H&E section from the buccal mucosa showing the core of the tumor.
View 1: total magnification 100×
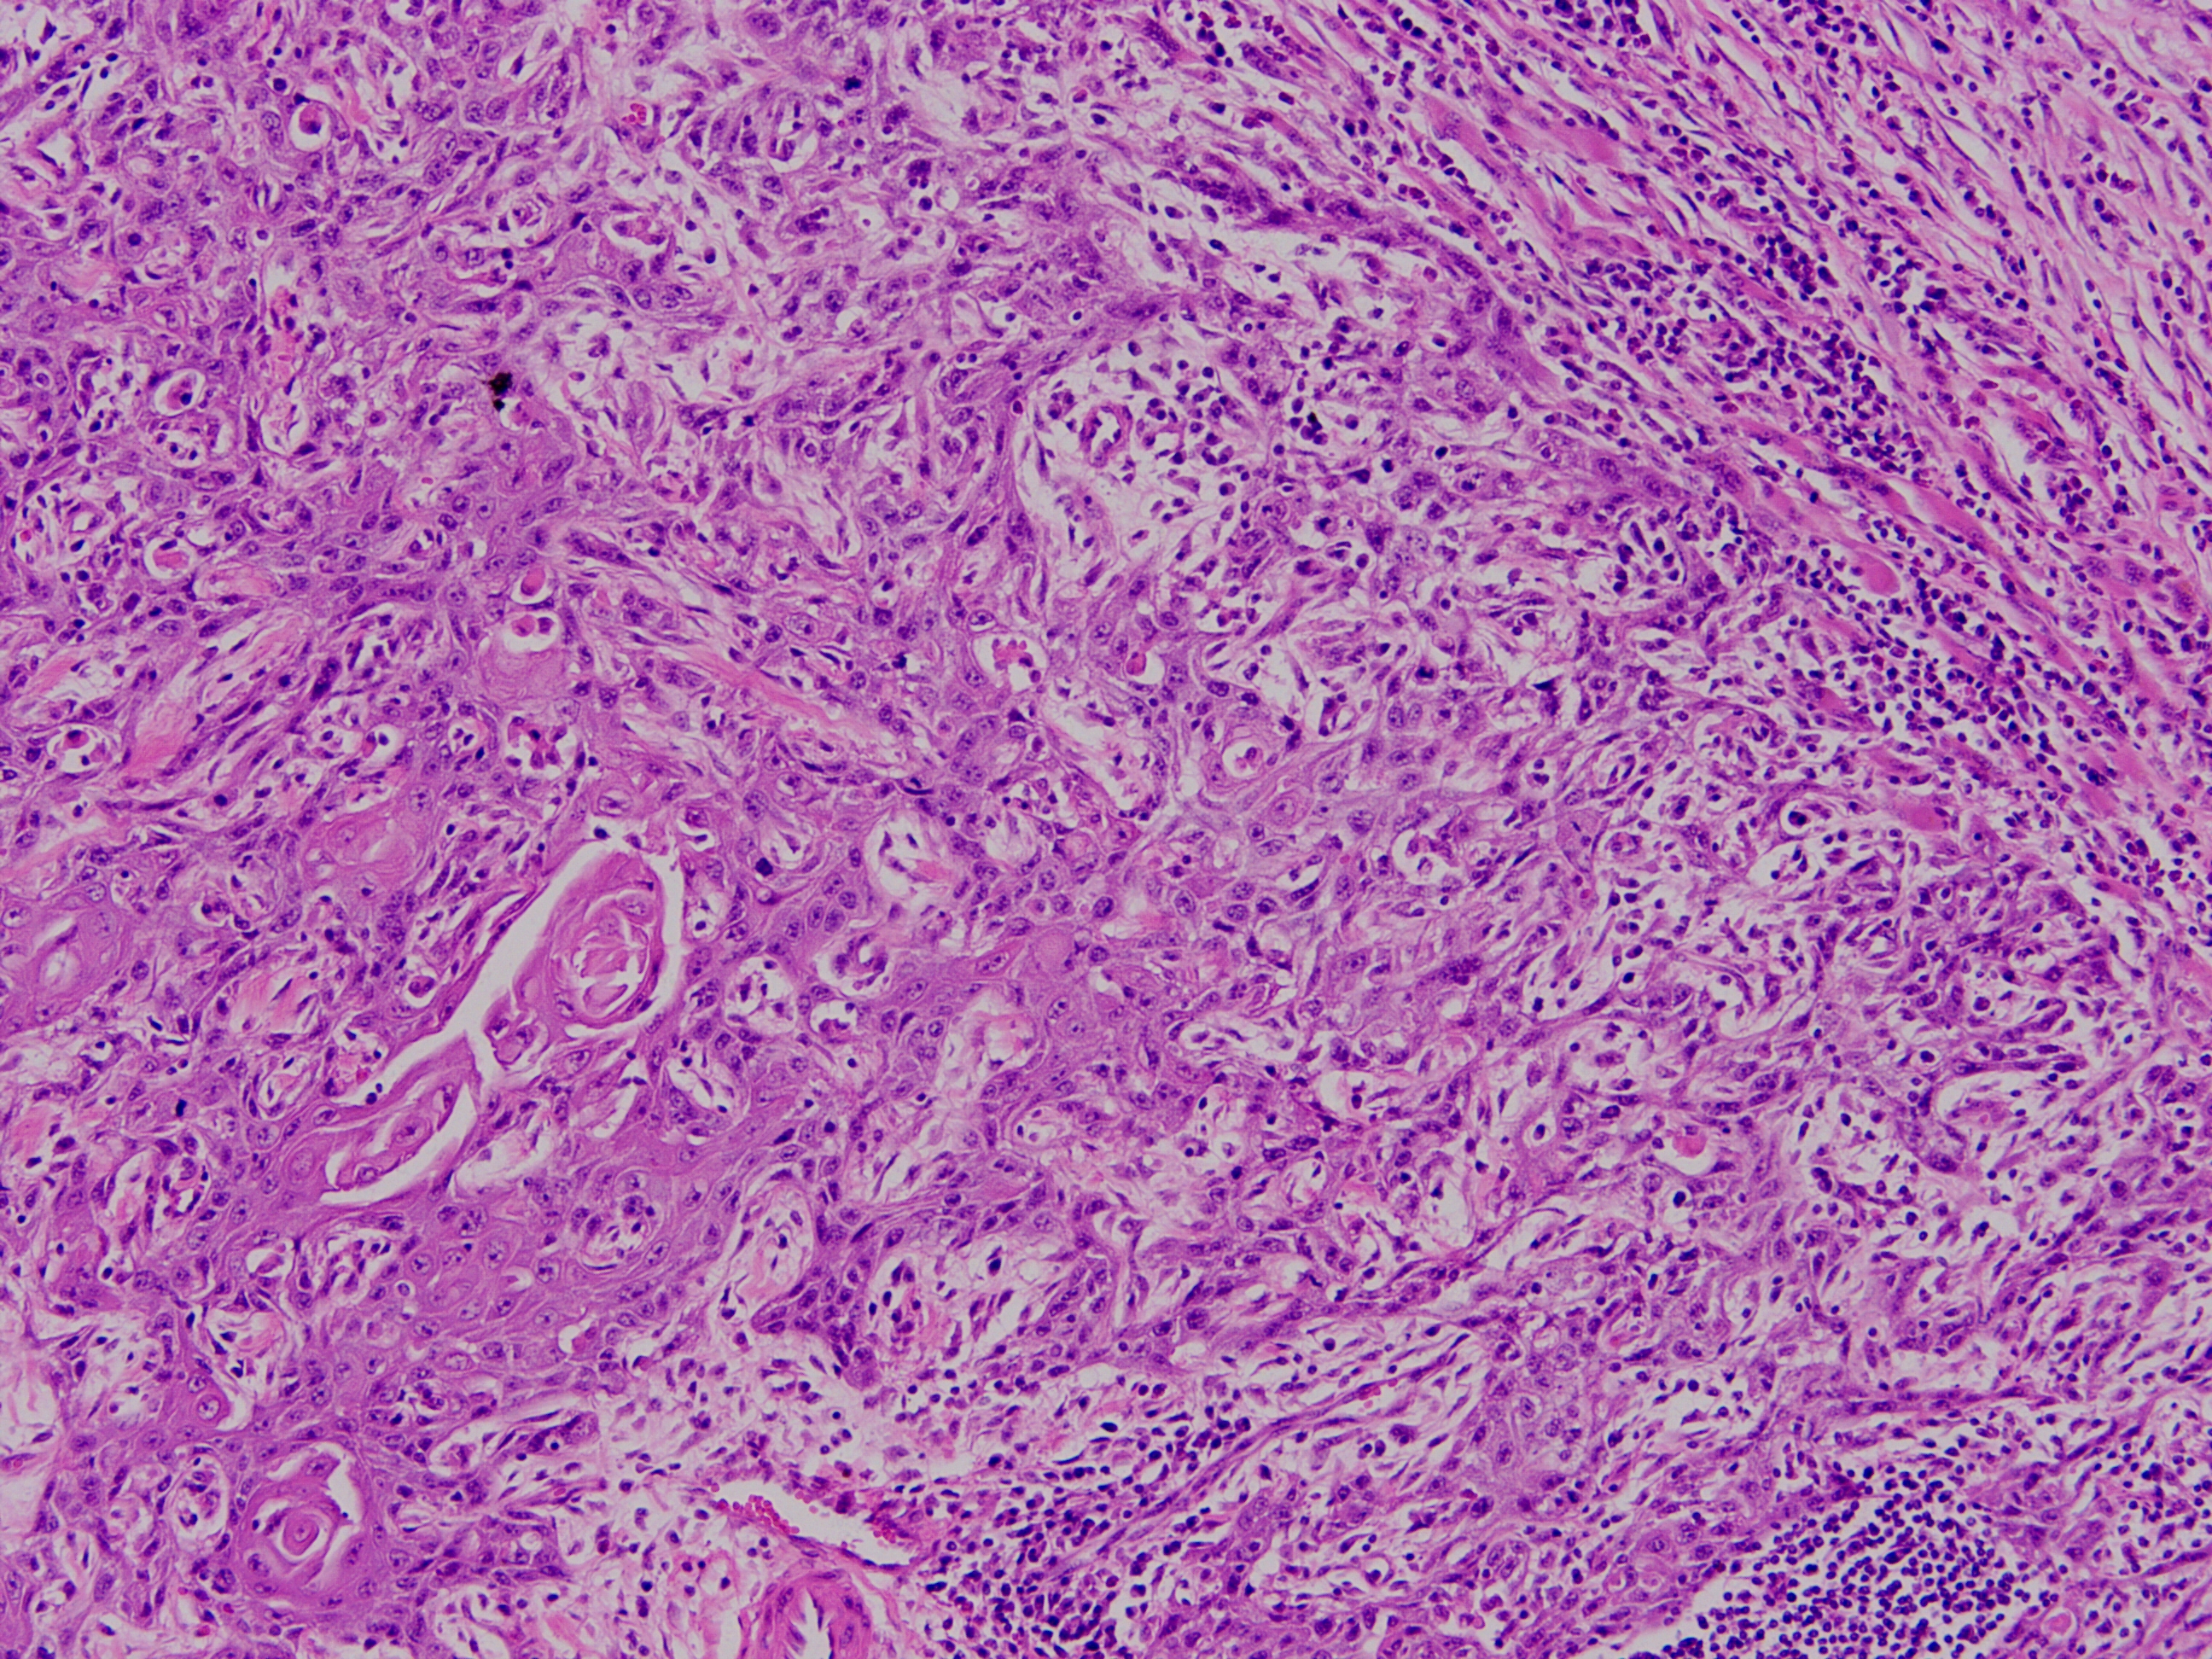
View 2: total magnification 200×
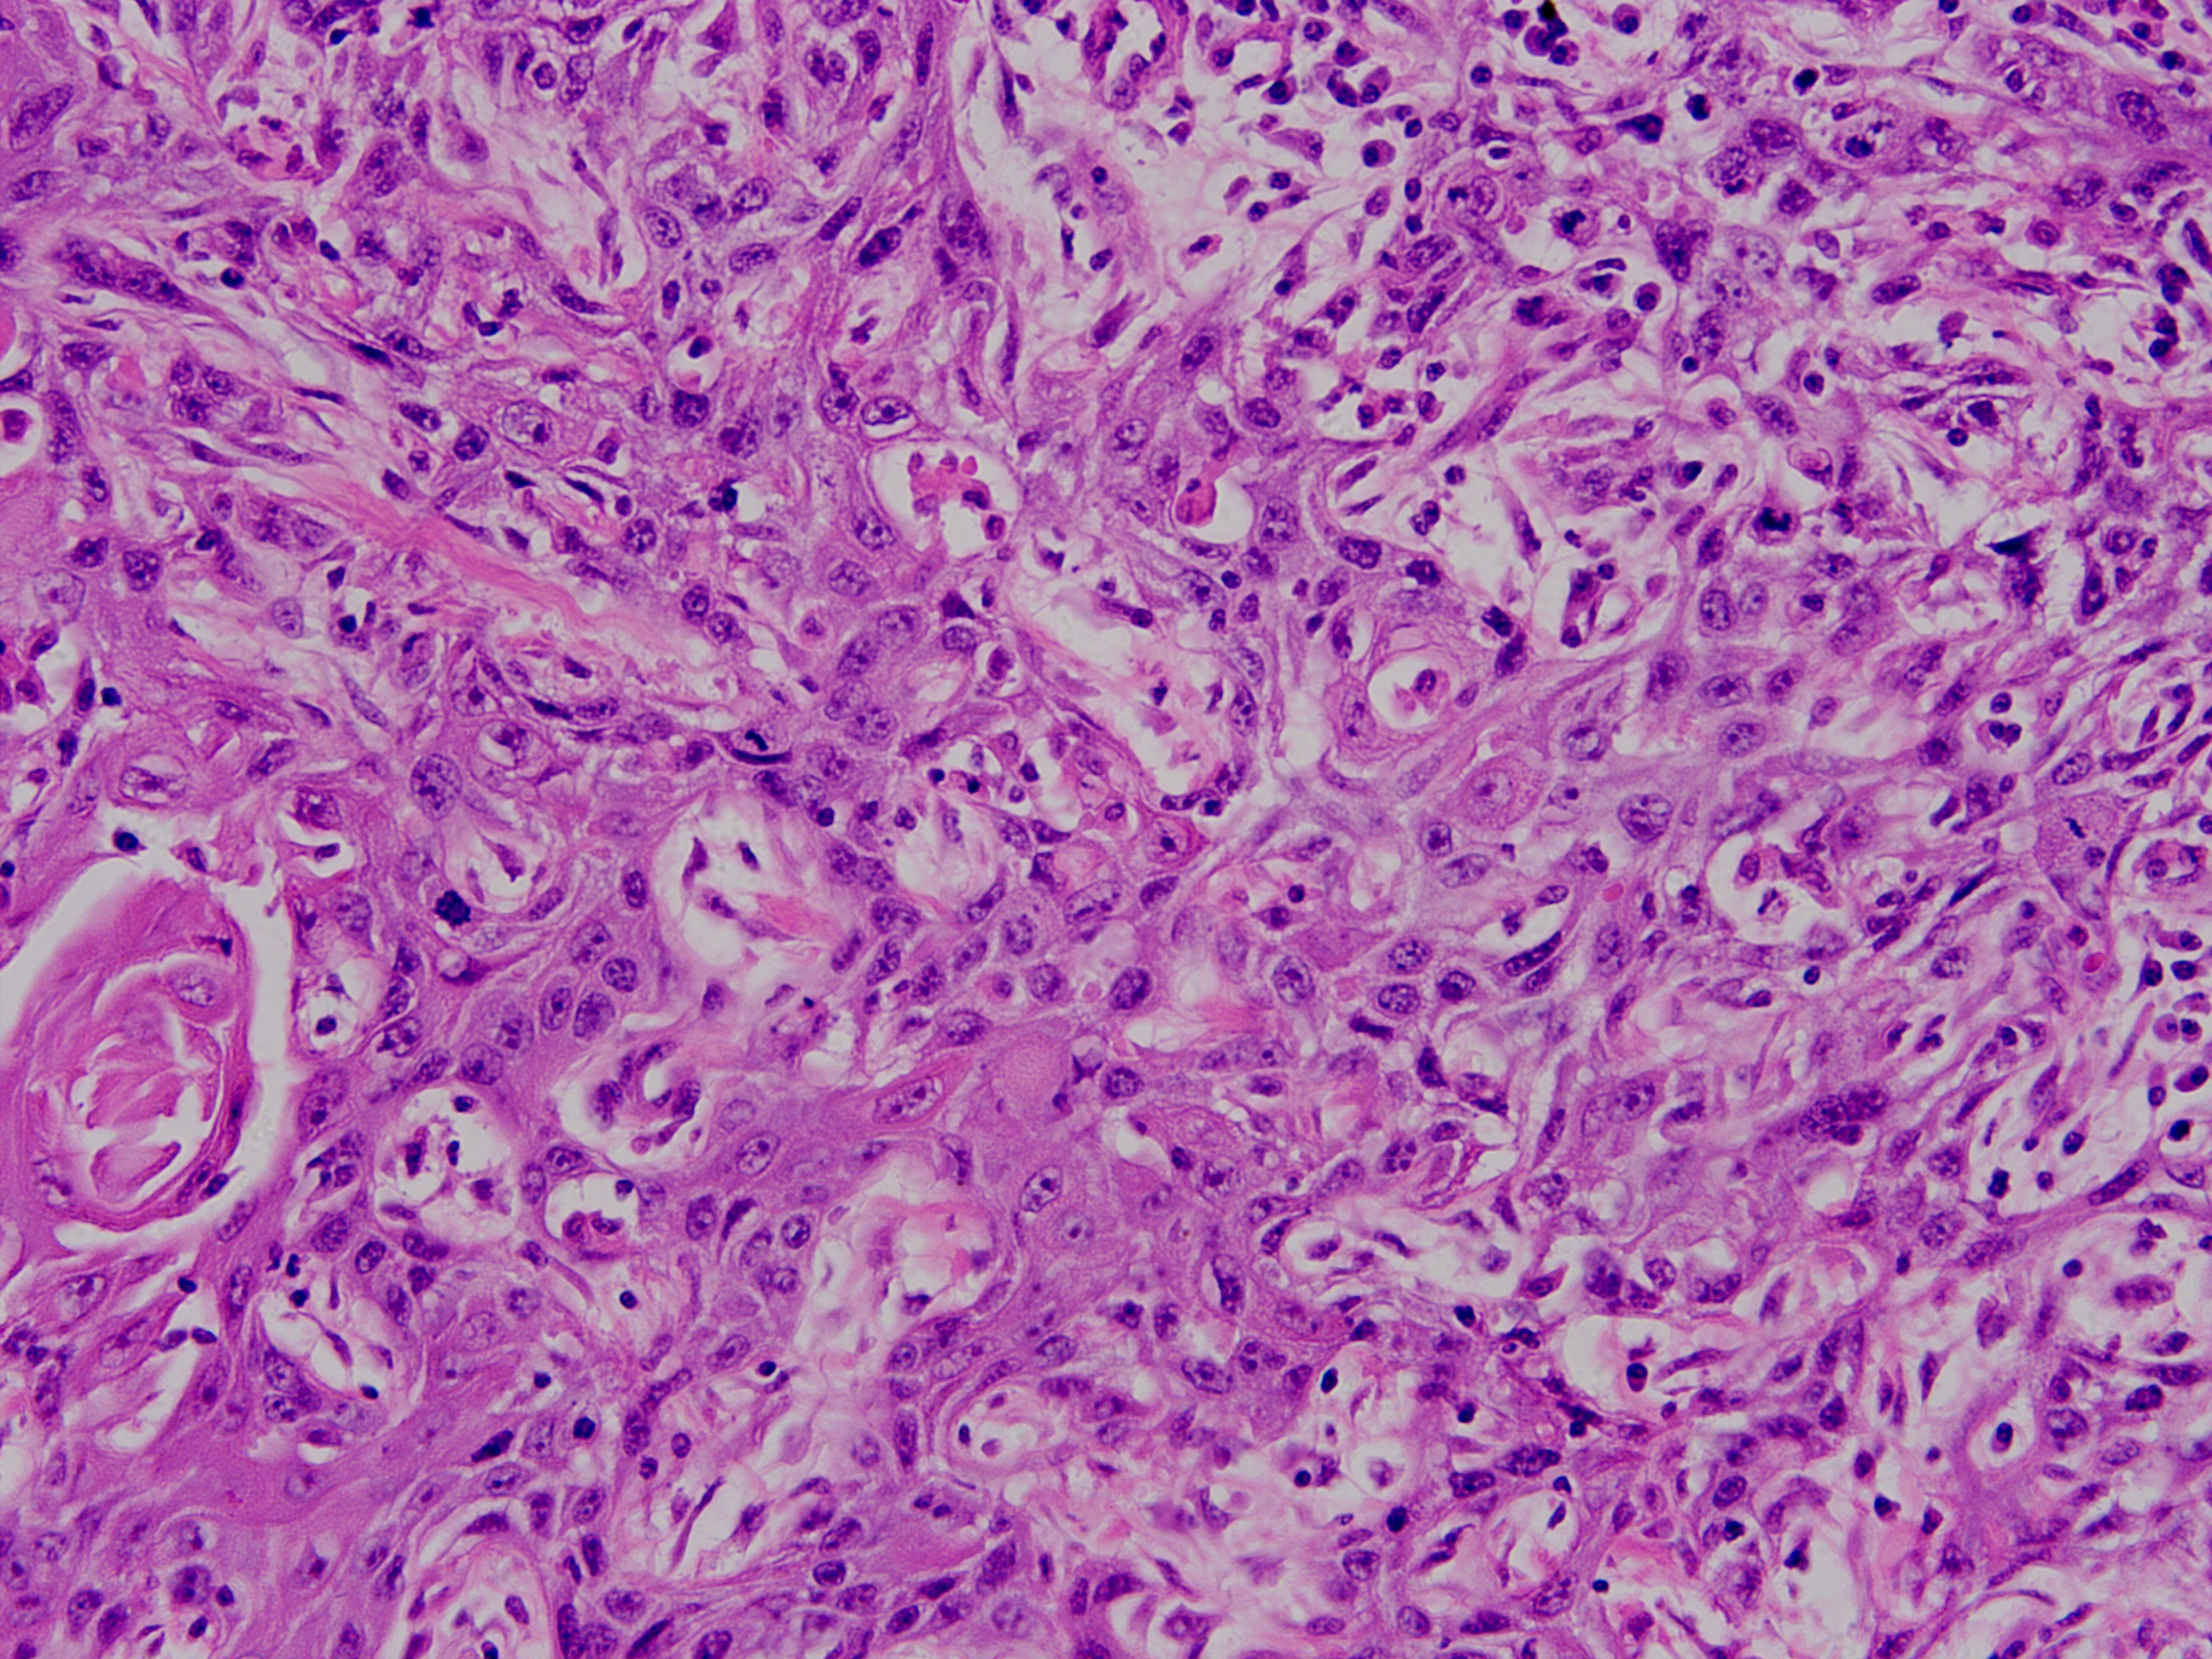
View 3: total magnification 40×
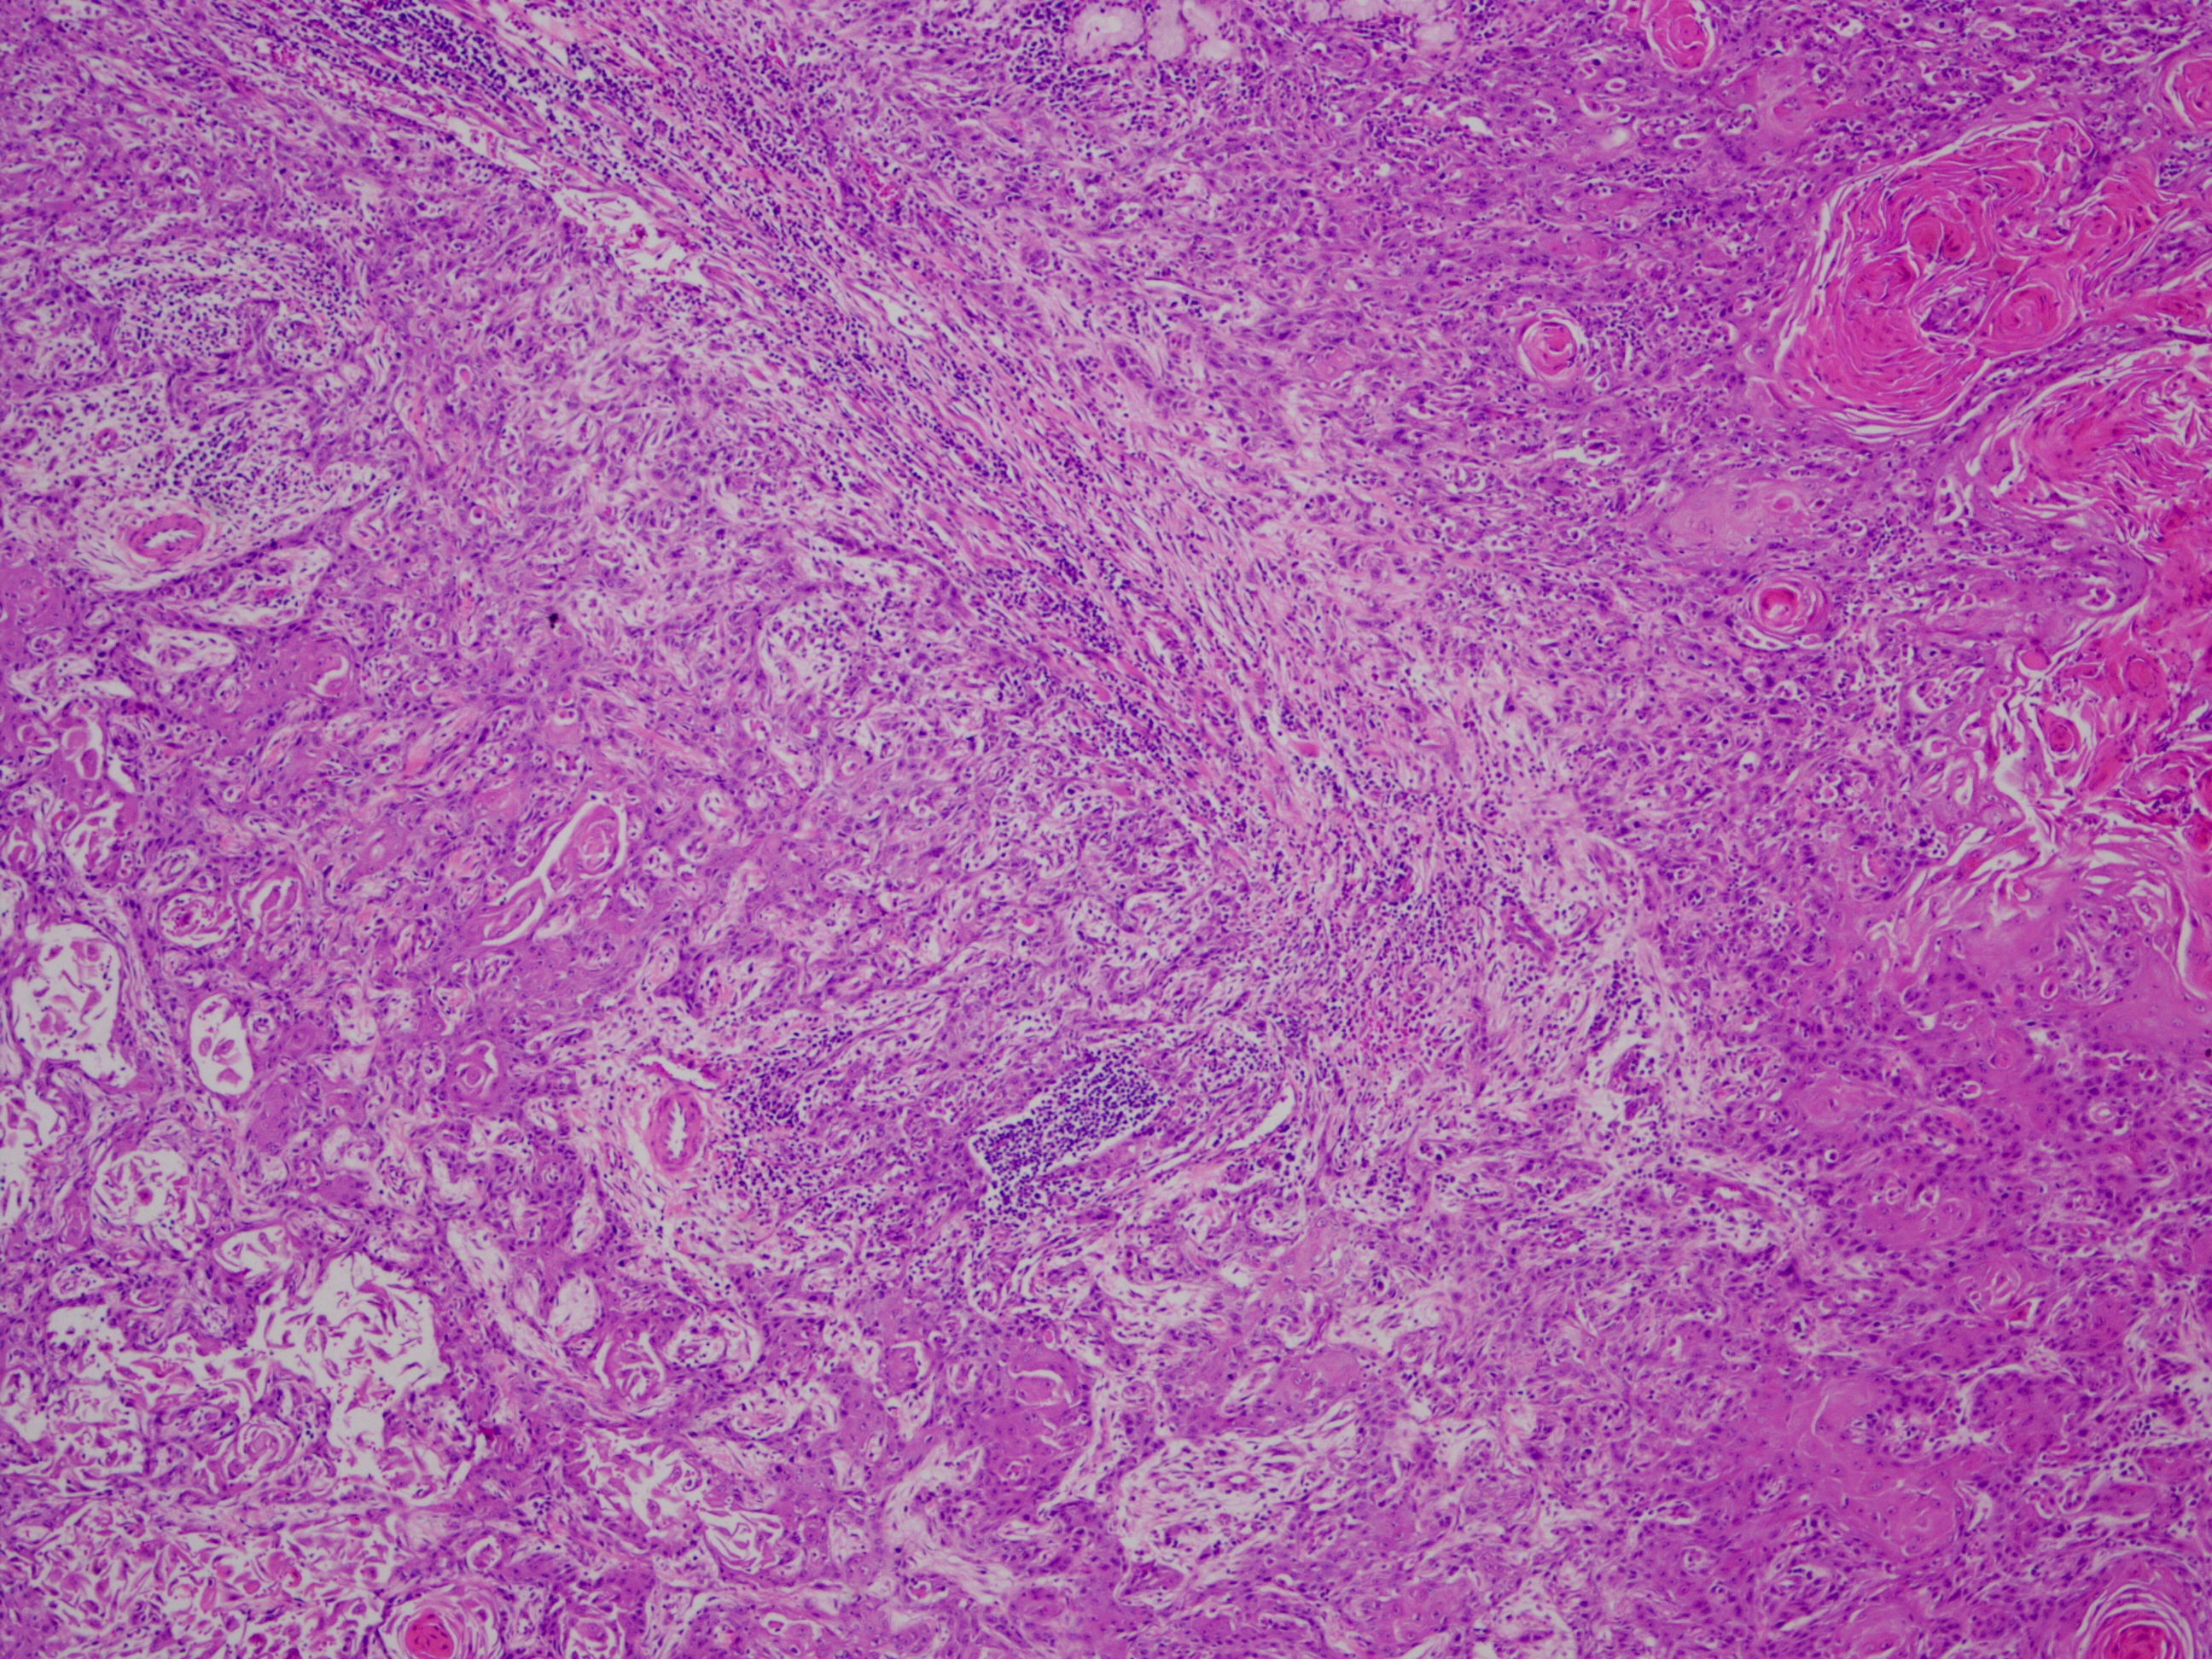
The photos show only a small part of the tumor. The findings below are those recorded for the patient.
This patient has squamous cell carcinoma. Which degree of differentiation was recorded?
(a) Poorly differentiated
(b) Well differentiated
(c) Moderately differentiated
Answer: (c) Moderately differentiated.
Recorded findings include regional lymph node metastasis. There is no record of perineural invasion (PNI) or intravascular tumor emboli. The resection margin was negative.